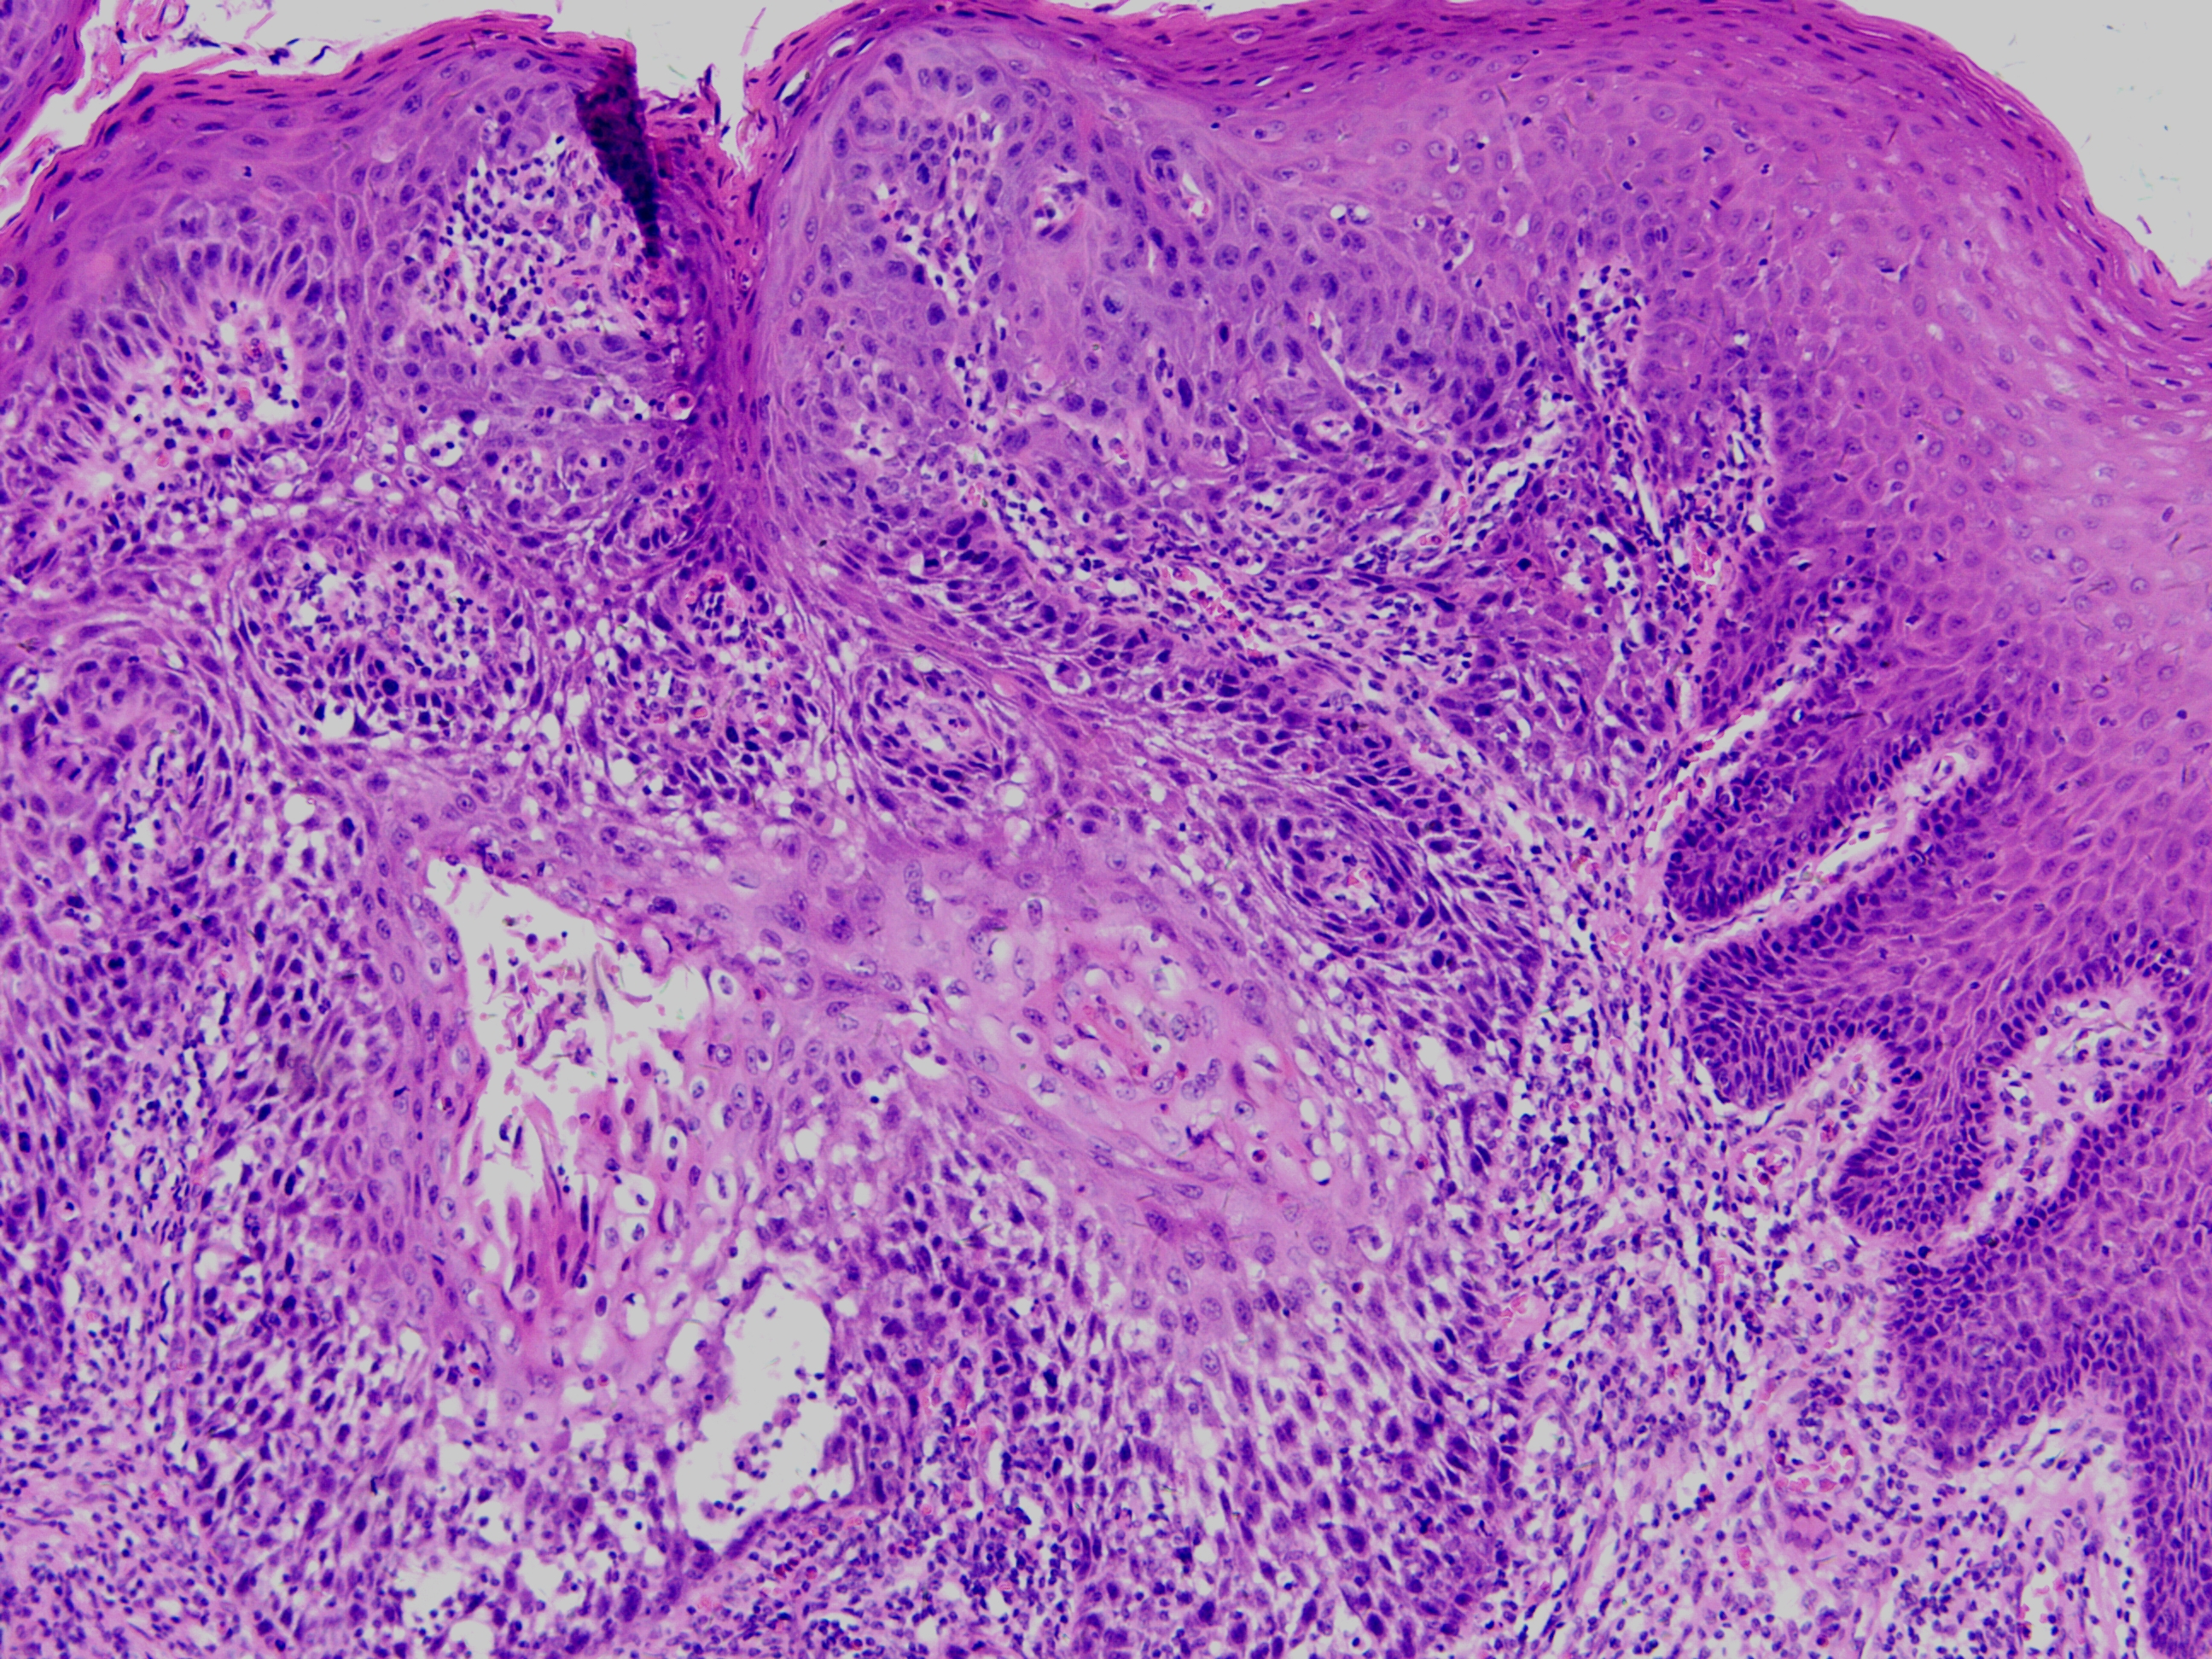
Figure 1. H&E, 10x objective.
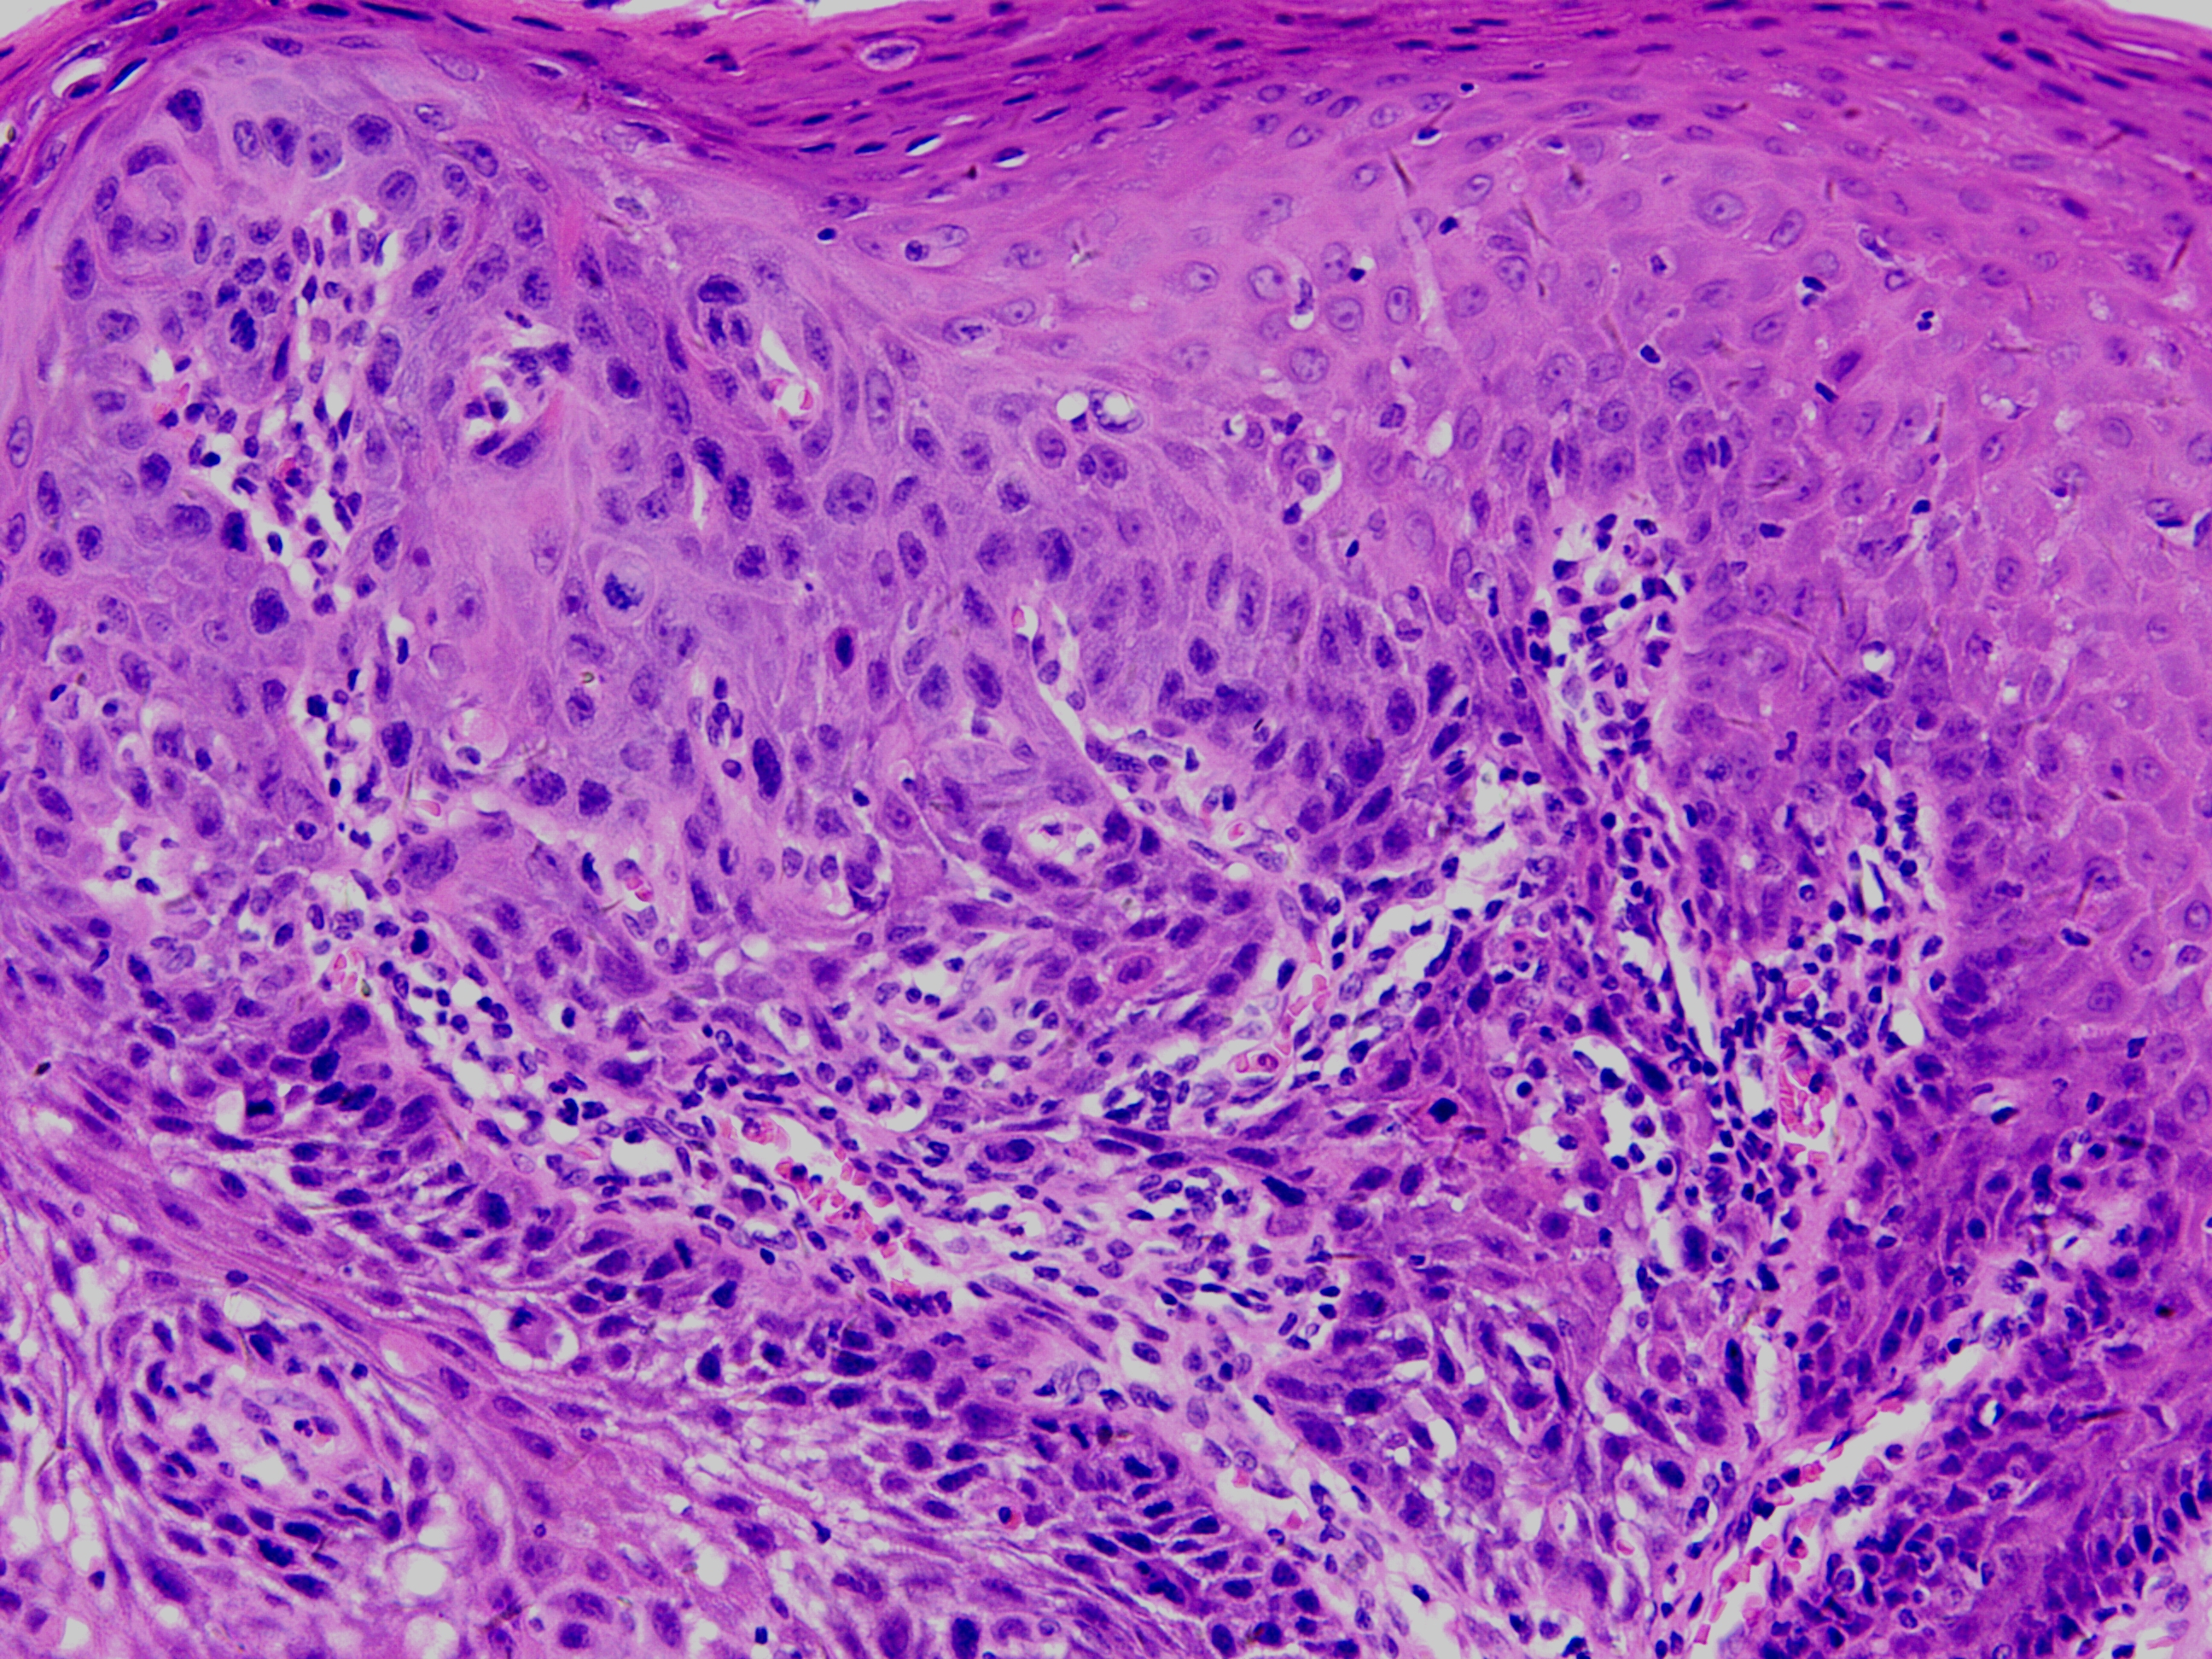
Figure 2. H&E, 20x objective.
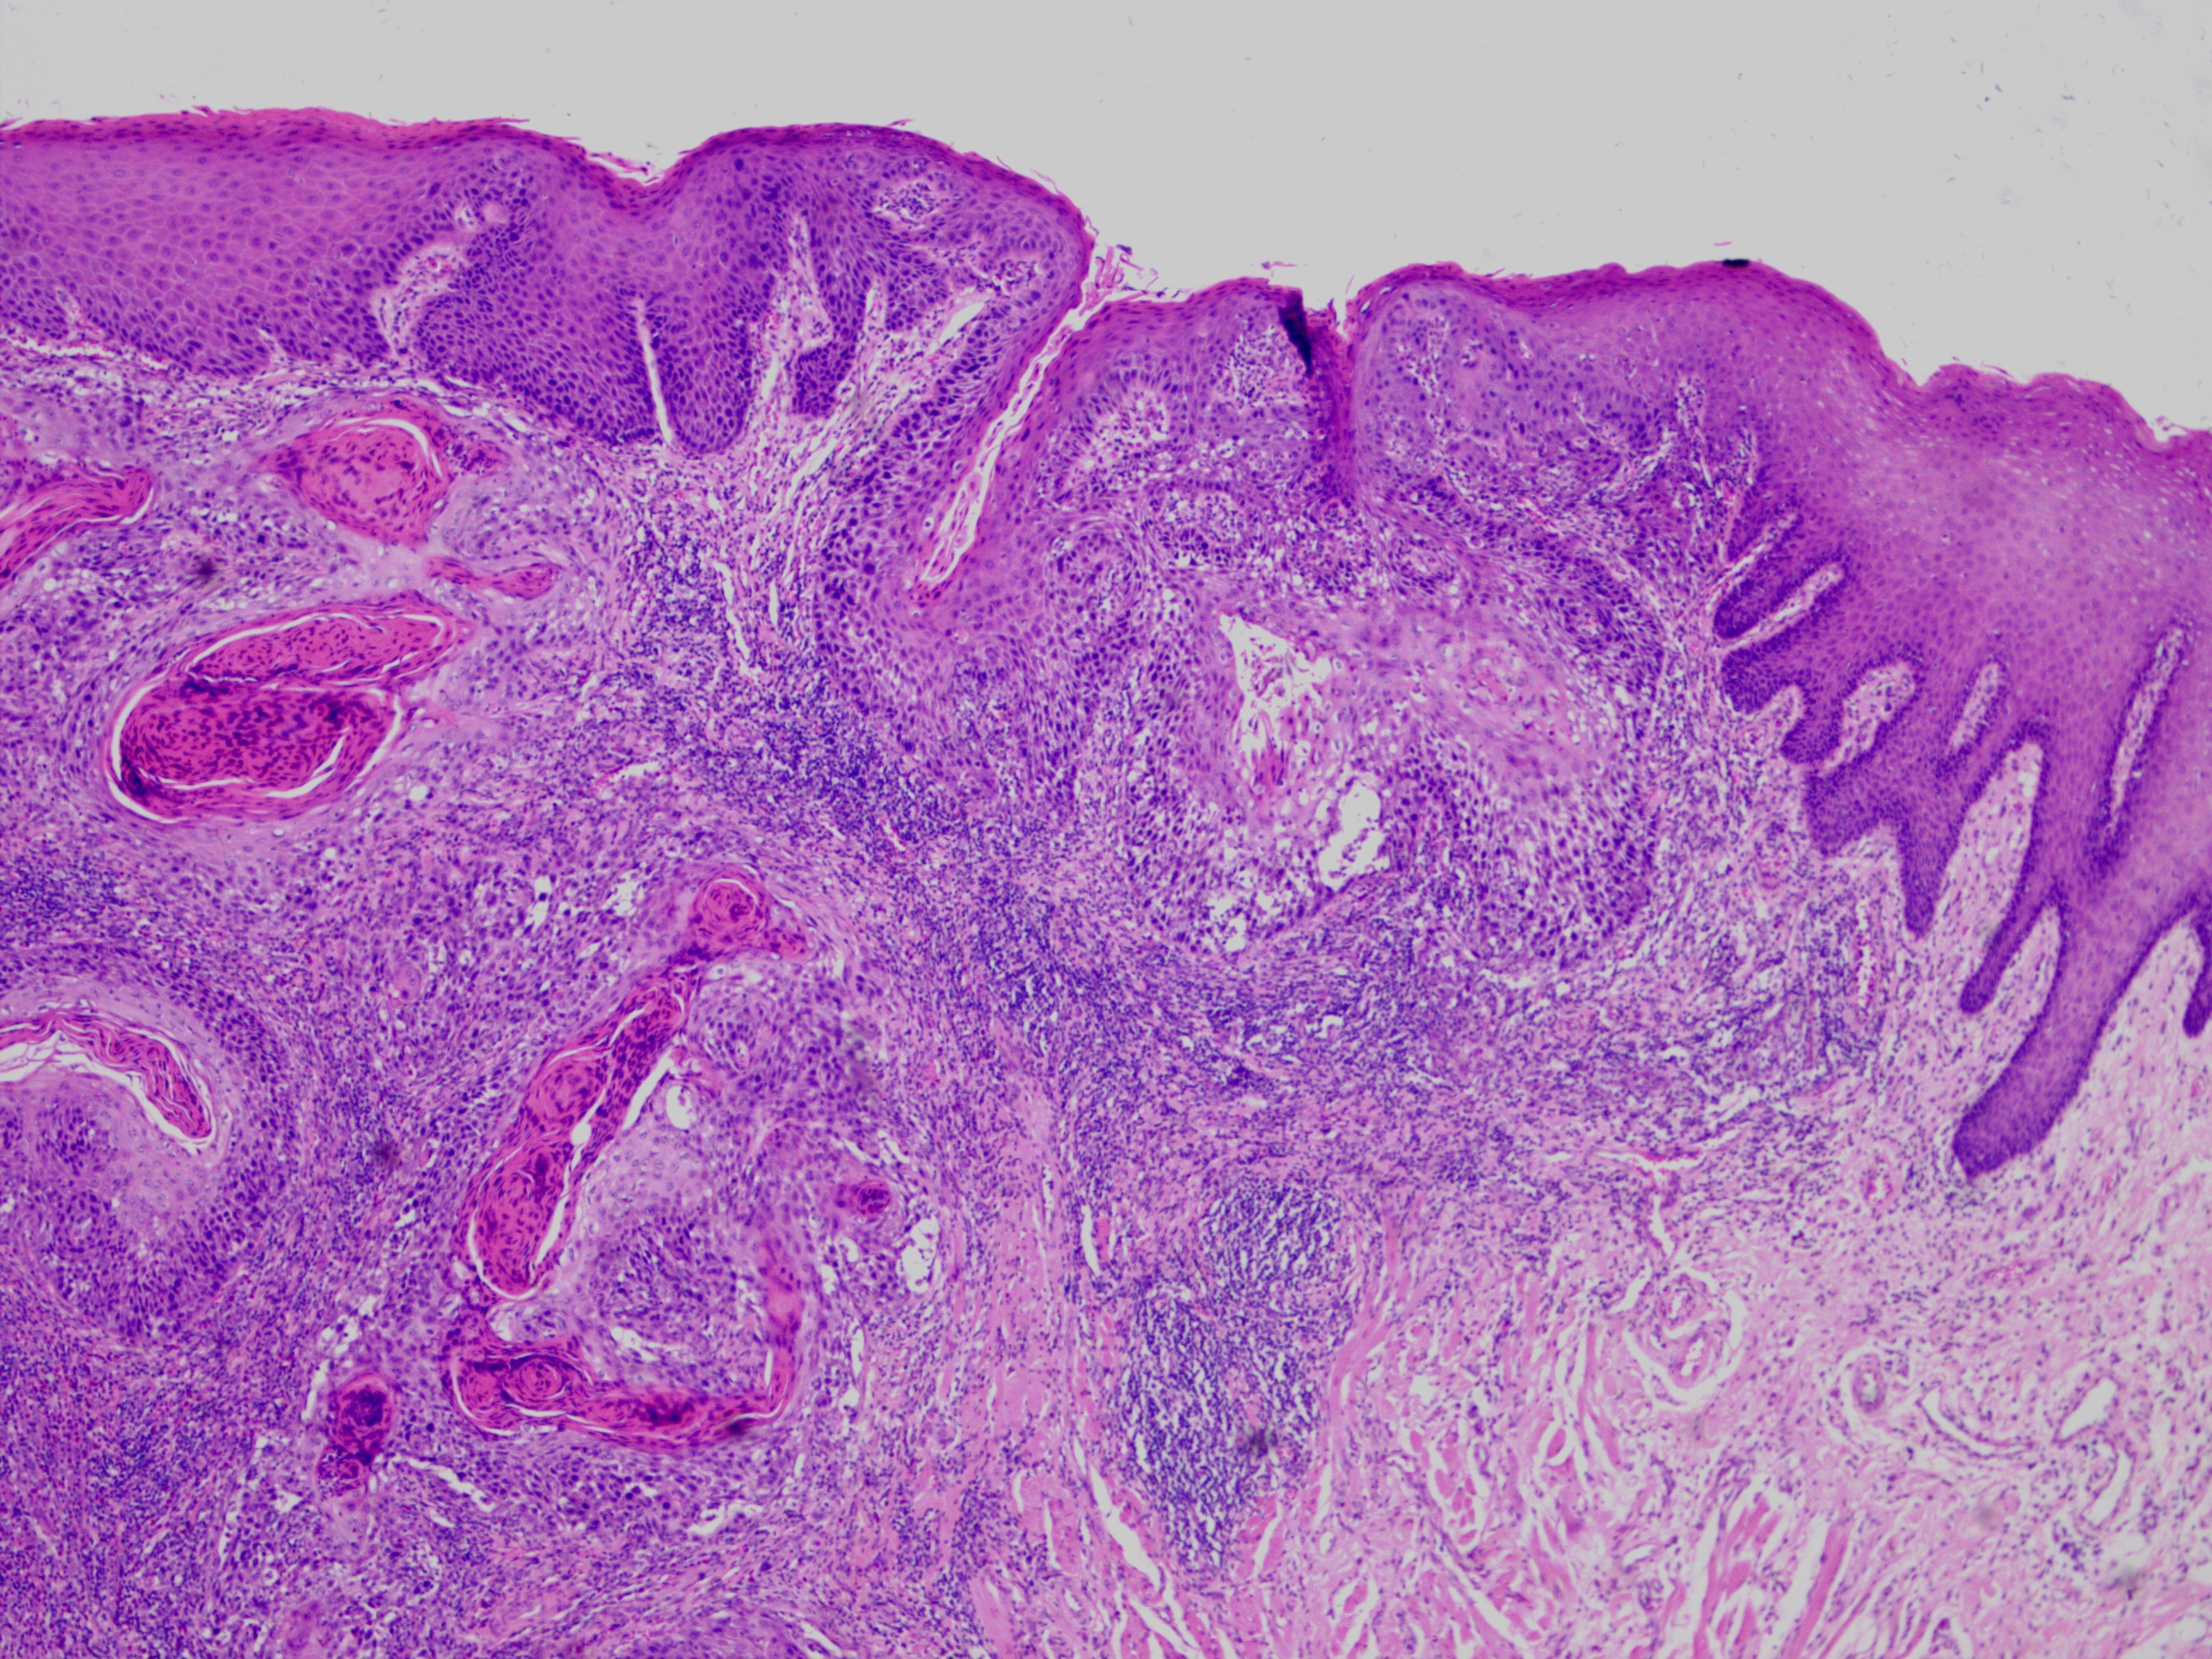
Figure 3. H&E, 4x objective.
Three views of one area: a lesion removed from the tongue, stained with H&E, showing the lesion.
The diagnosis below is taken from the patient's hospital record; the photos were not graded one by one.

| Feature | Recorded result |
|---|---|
| Diagnosis | oral squamous cell carcinoma |
| Tumor differentiation | well differentiated |